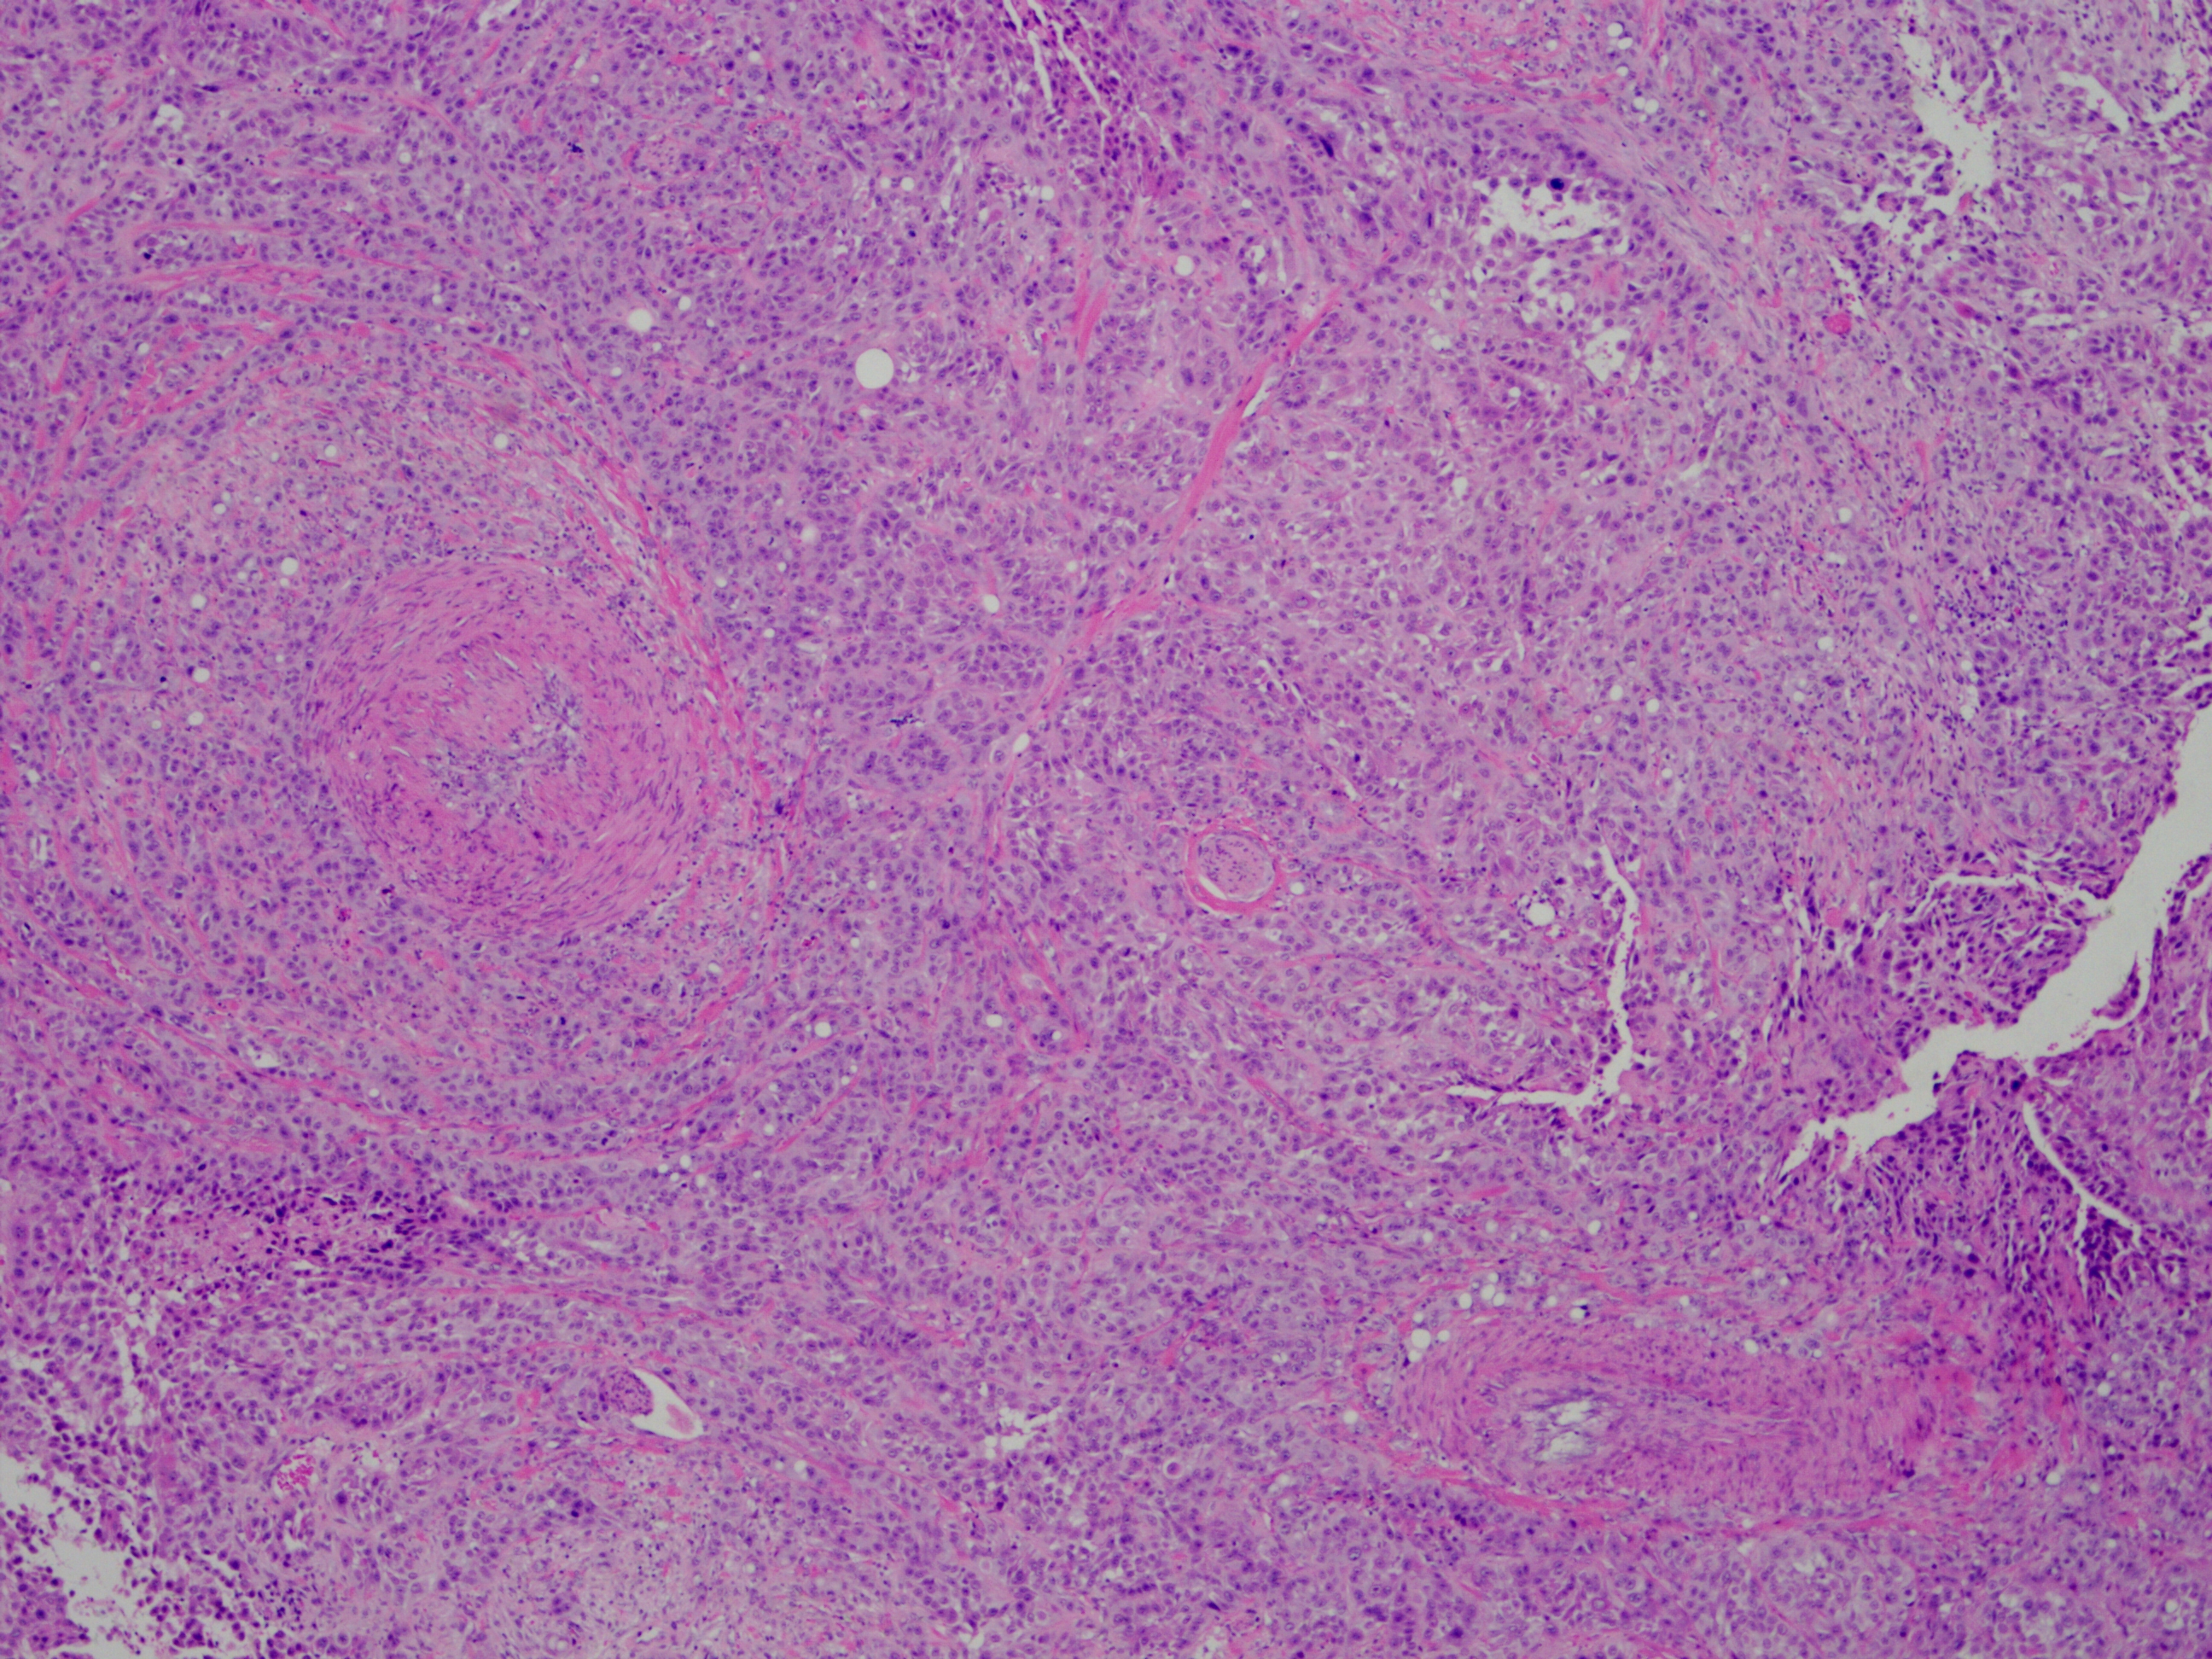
Image 1: H&E stain, original magnification ×40.
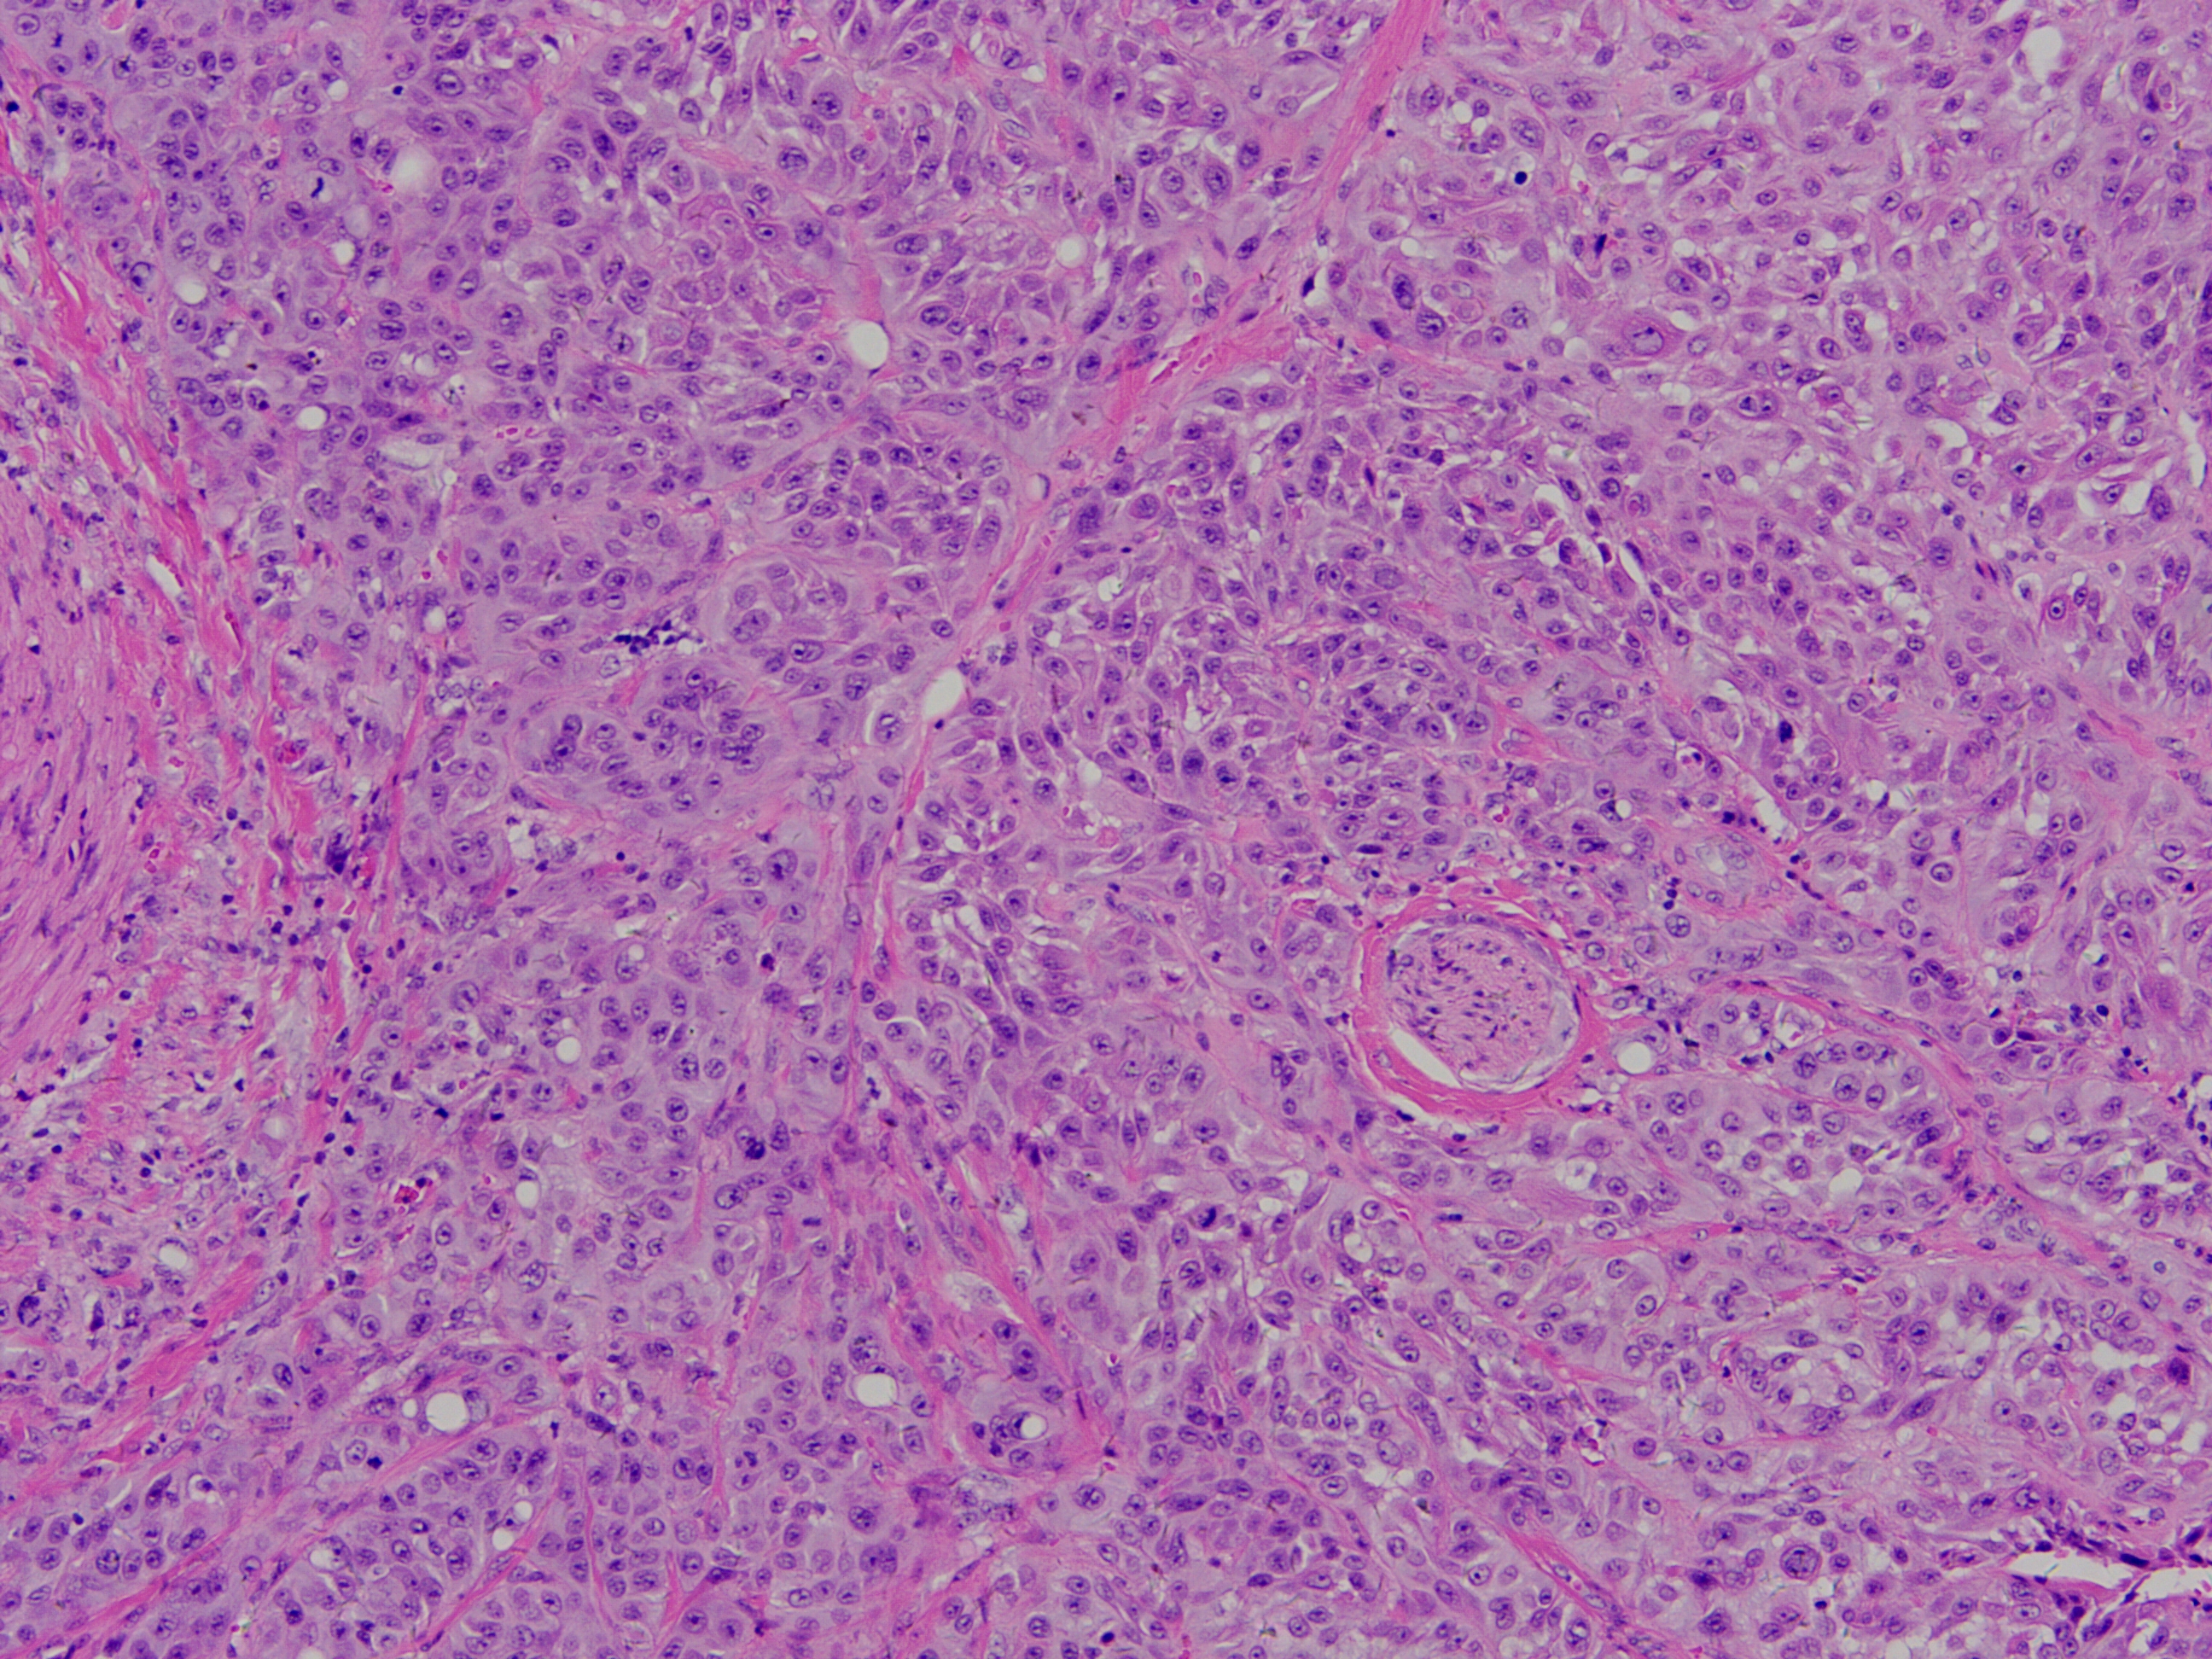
Image 2: H&E stain, original magnification ×100.
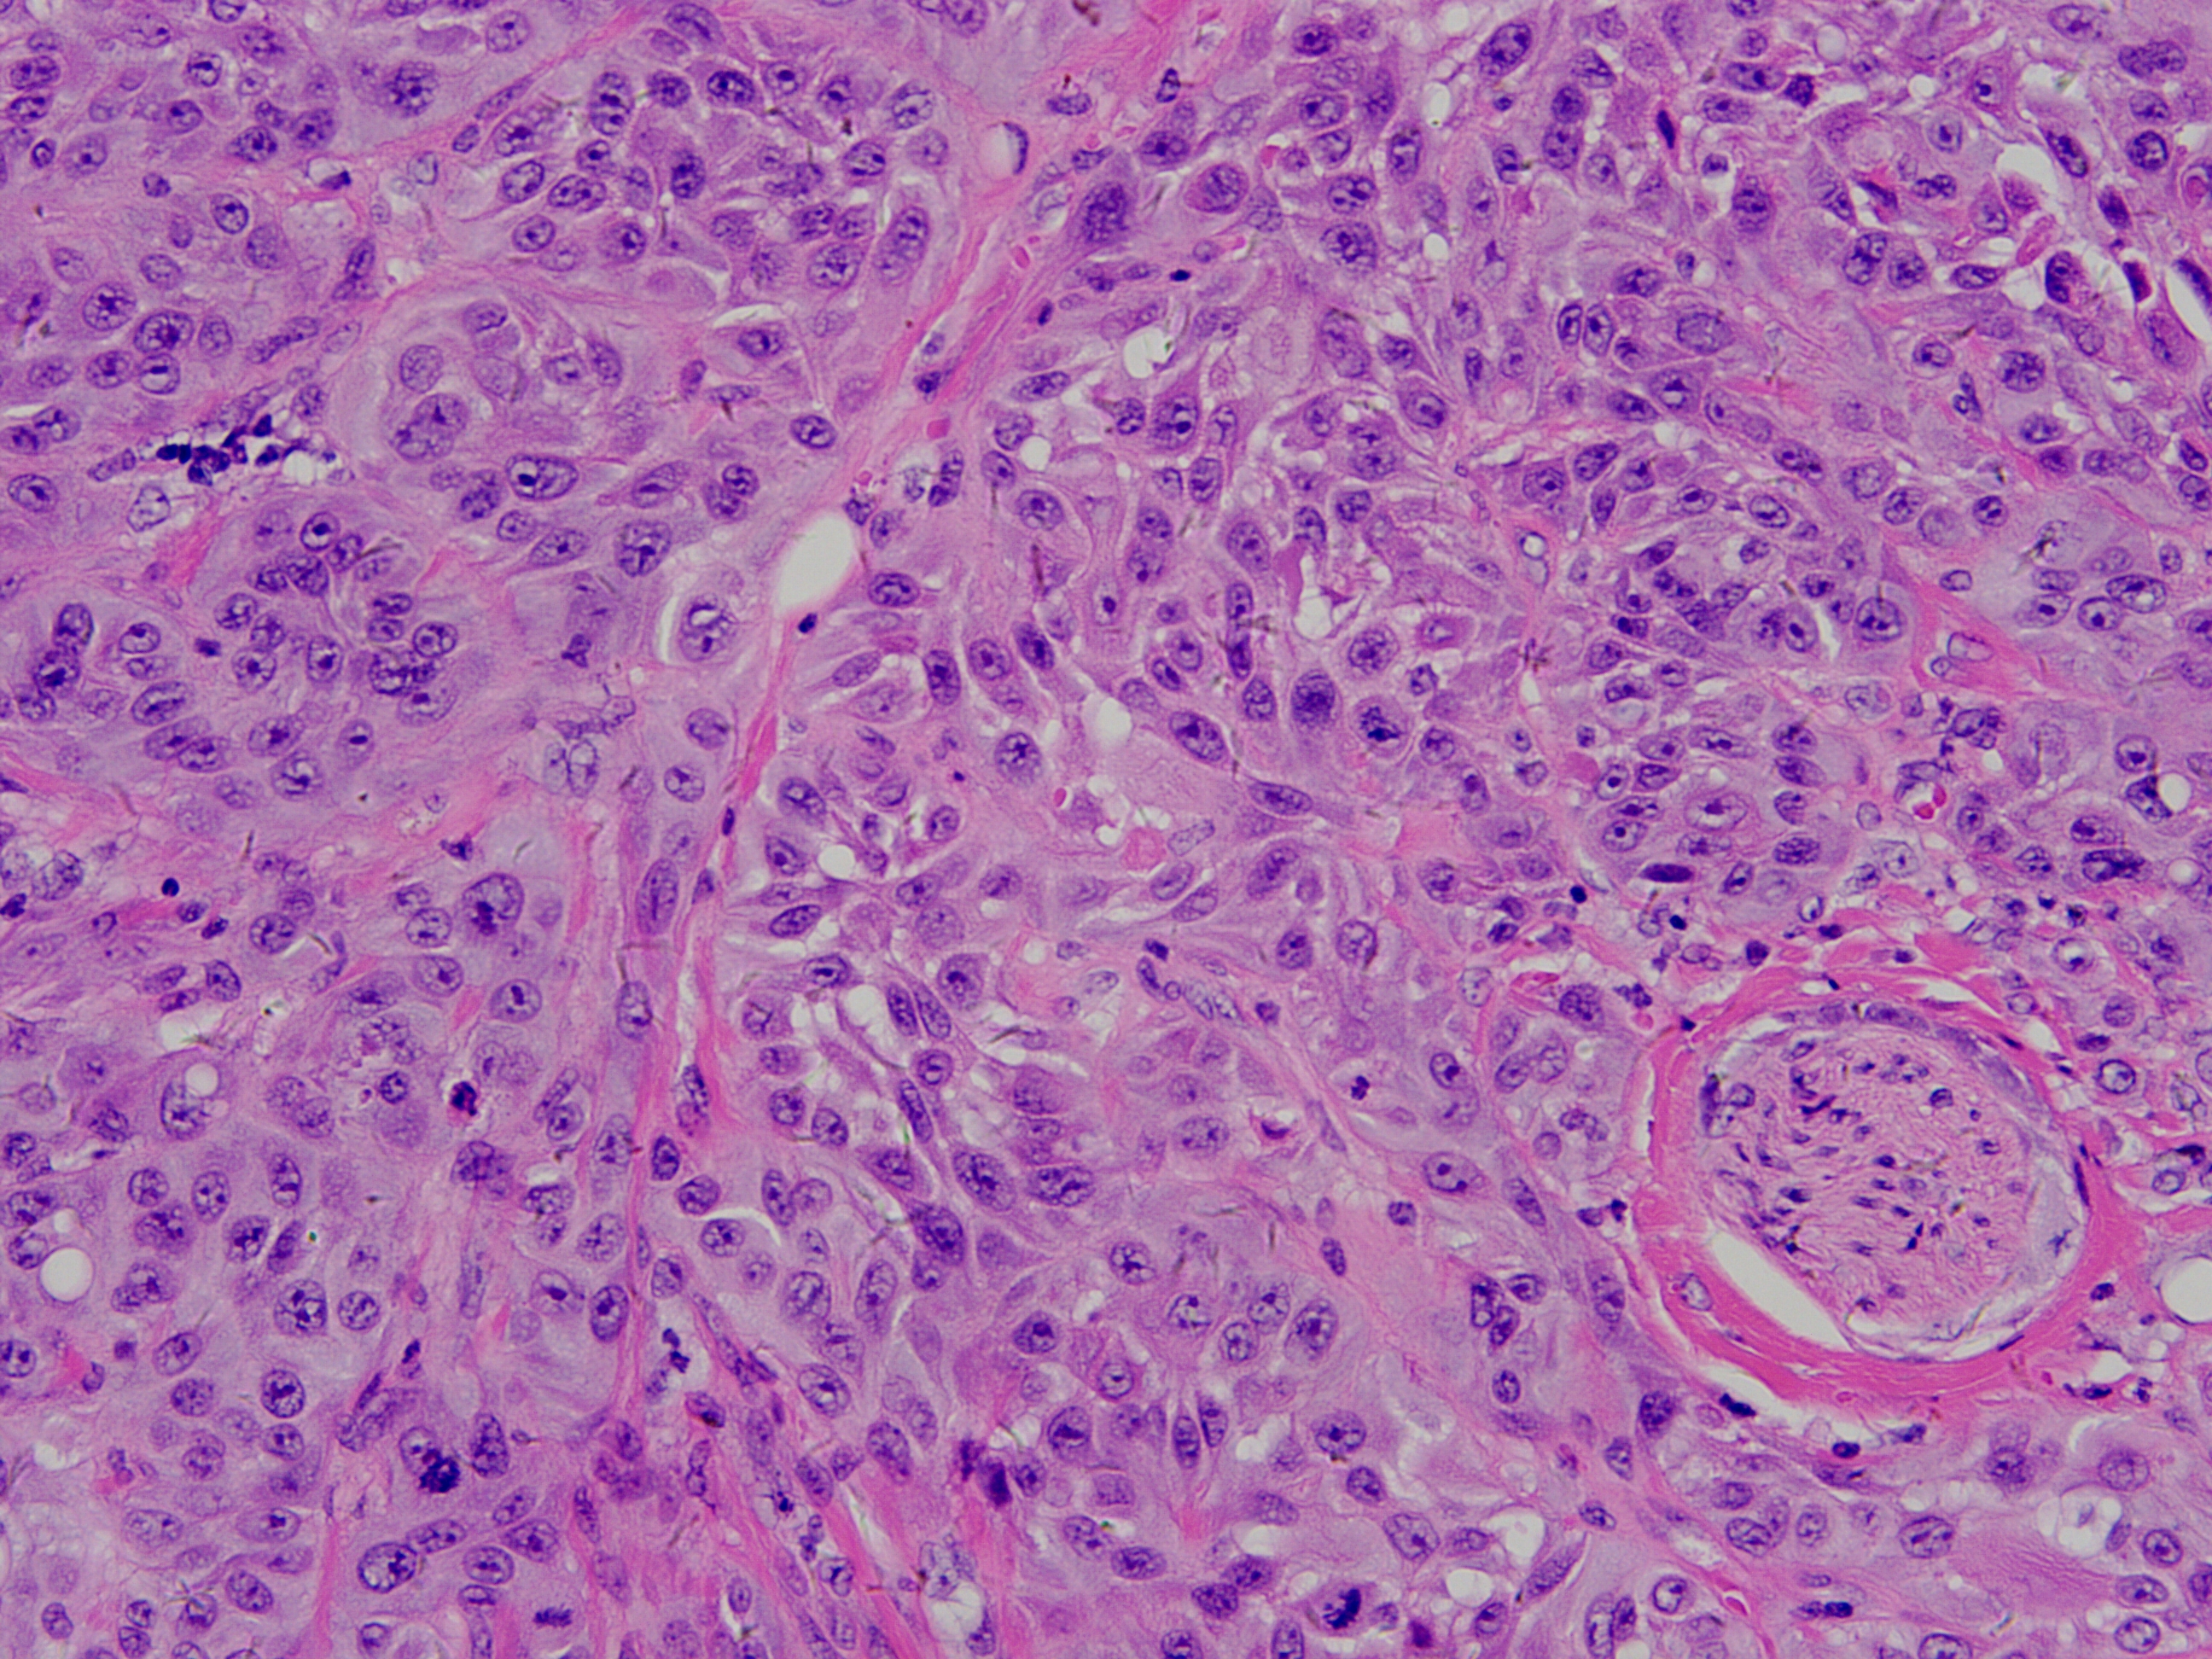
Image 3: H&E stain, original magnification ×200.
Light microscopy, hematoxylin and eosin stain, tissue from the oropharynx or palate. In view is the tumor.
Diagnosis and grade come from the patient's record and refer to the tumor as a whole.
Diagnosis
Poorly differentiated squamous cell carcinoma of the oropharynx or palate.